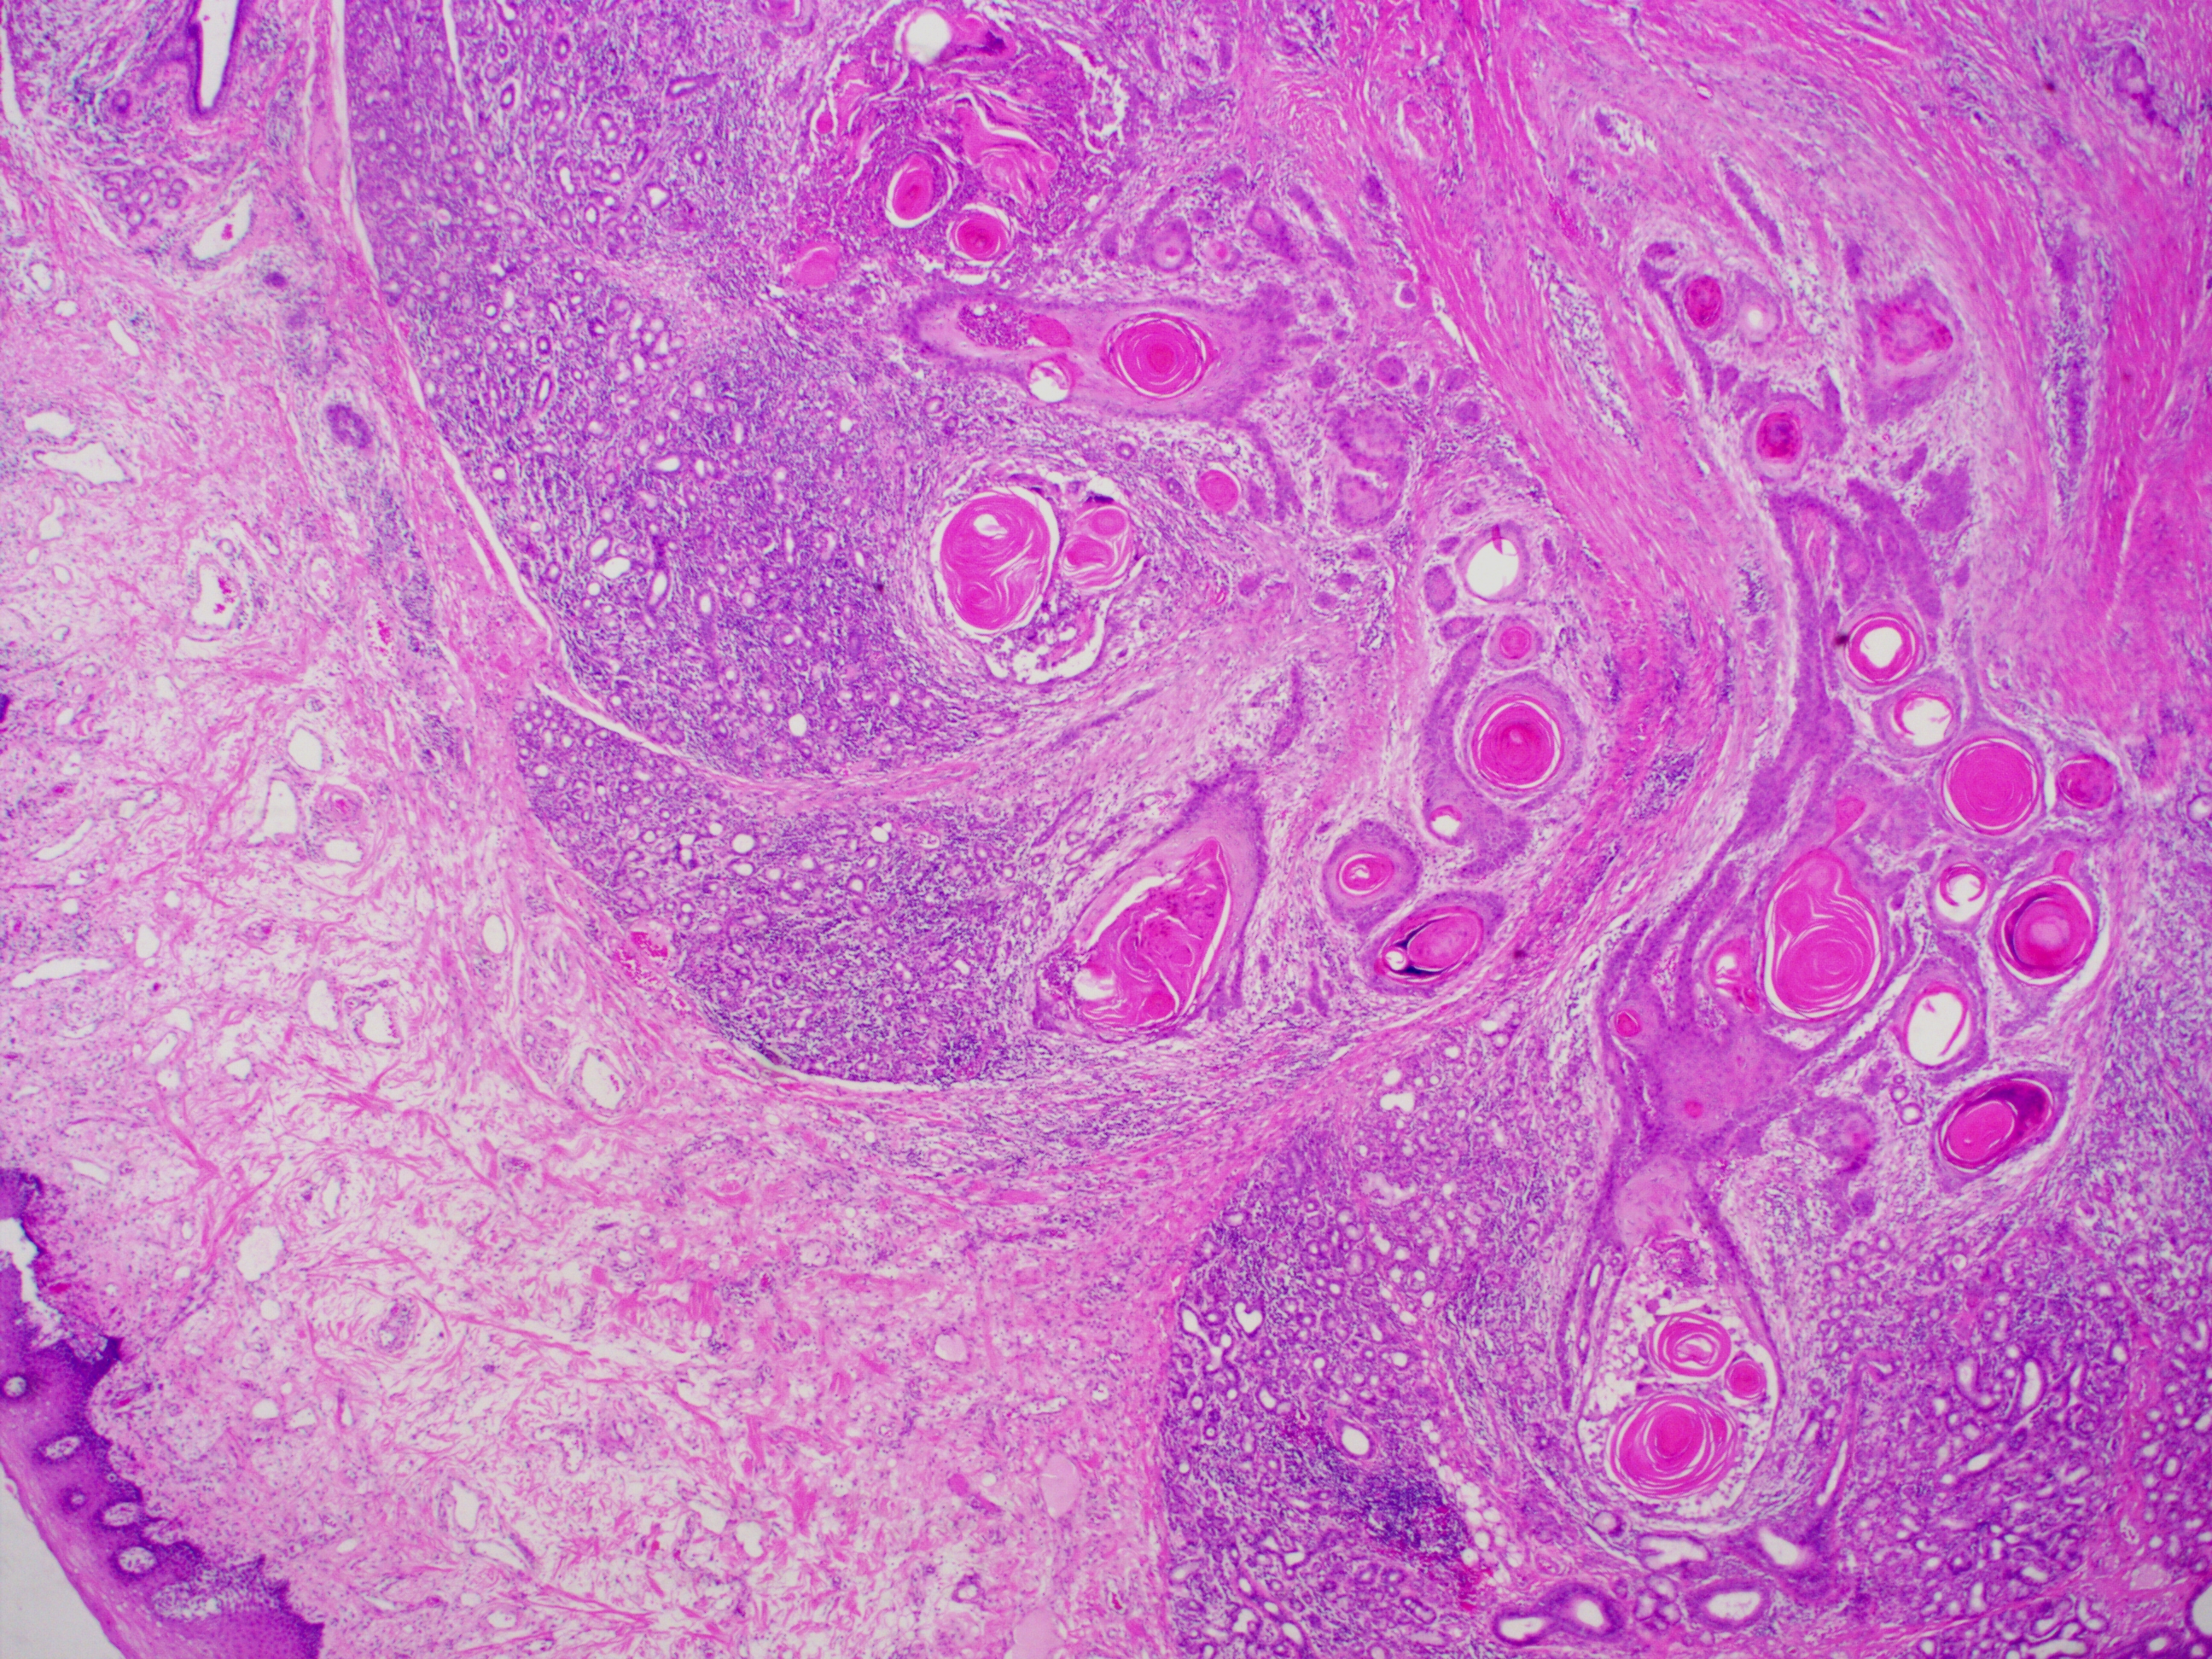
Figure 1. H&E, original magnification ×20.
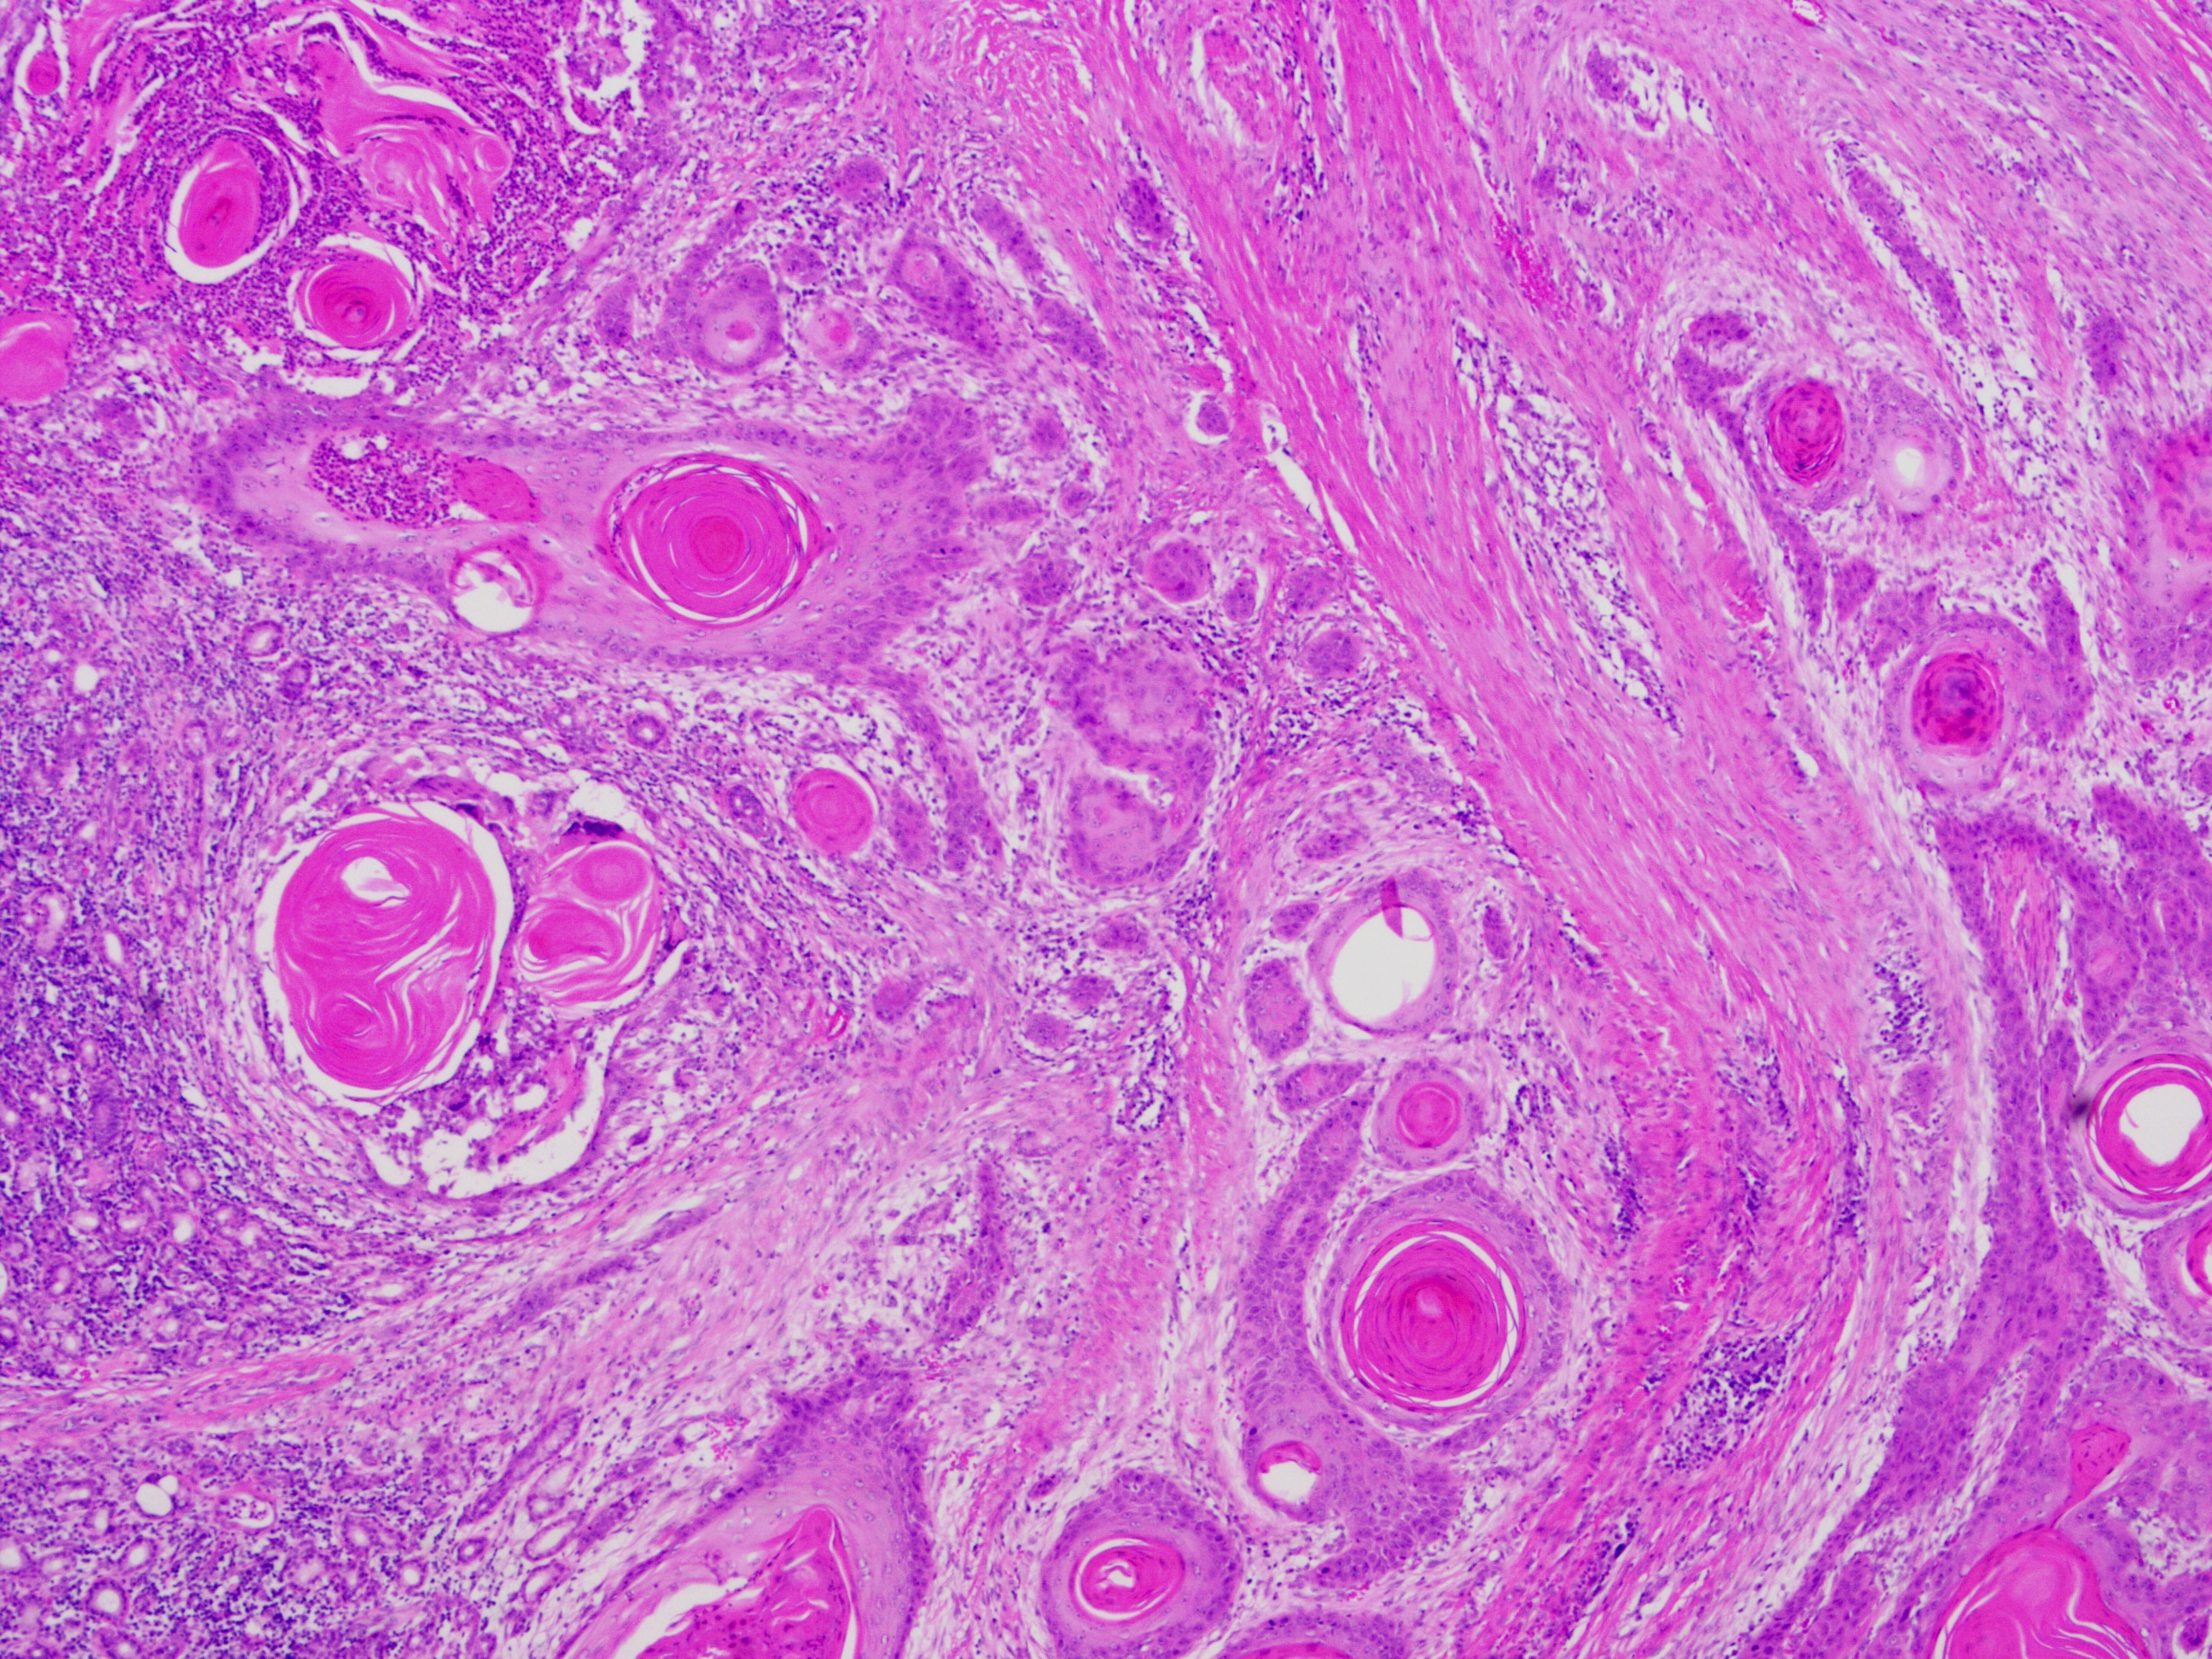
Figure 2. H&E, original magnification ×40.
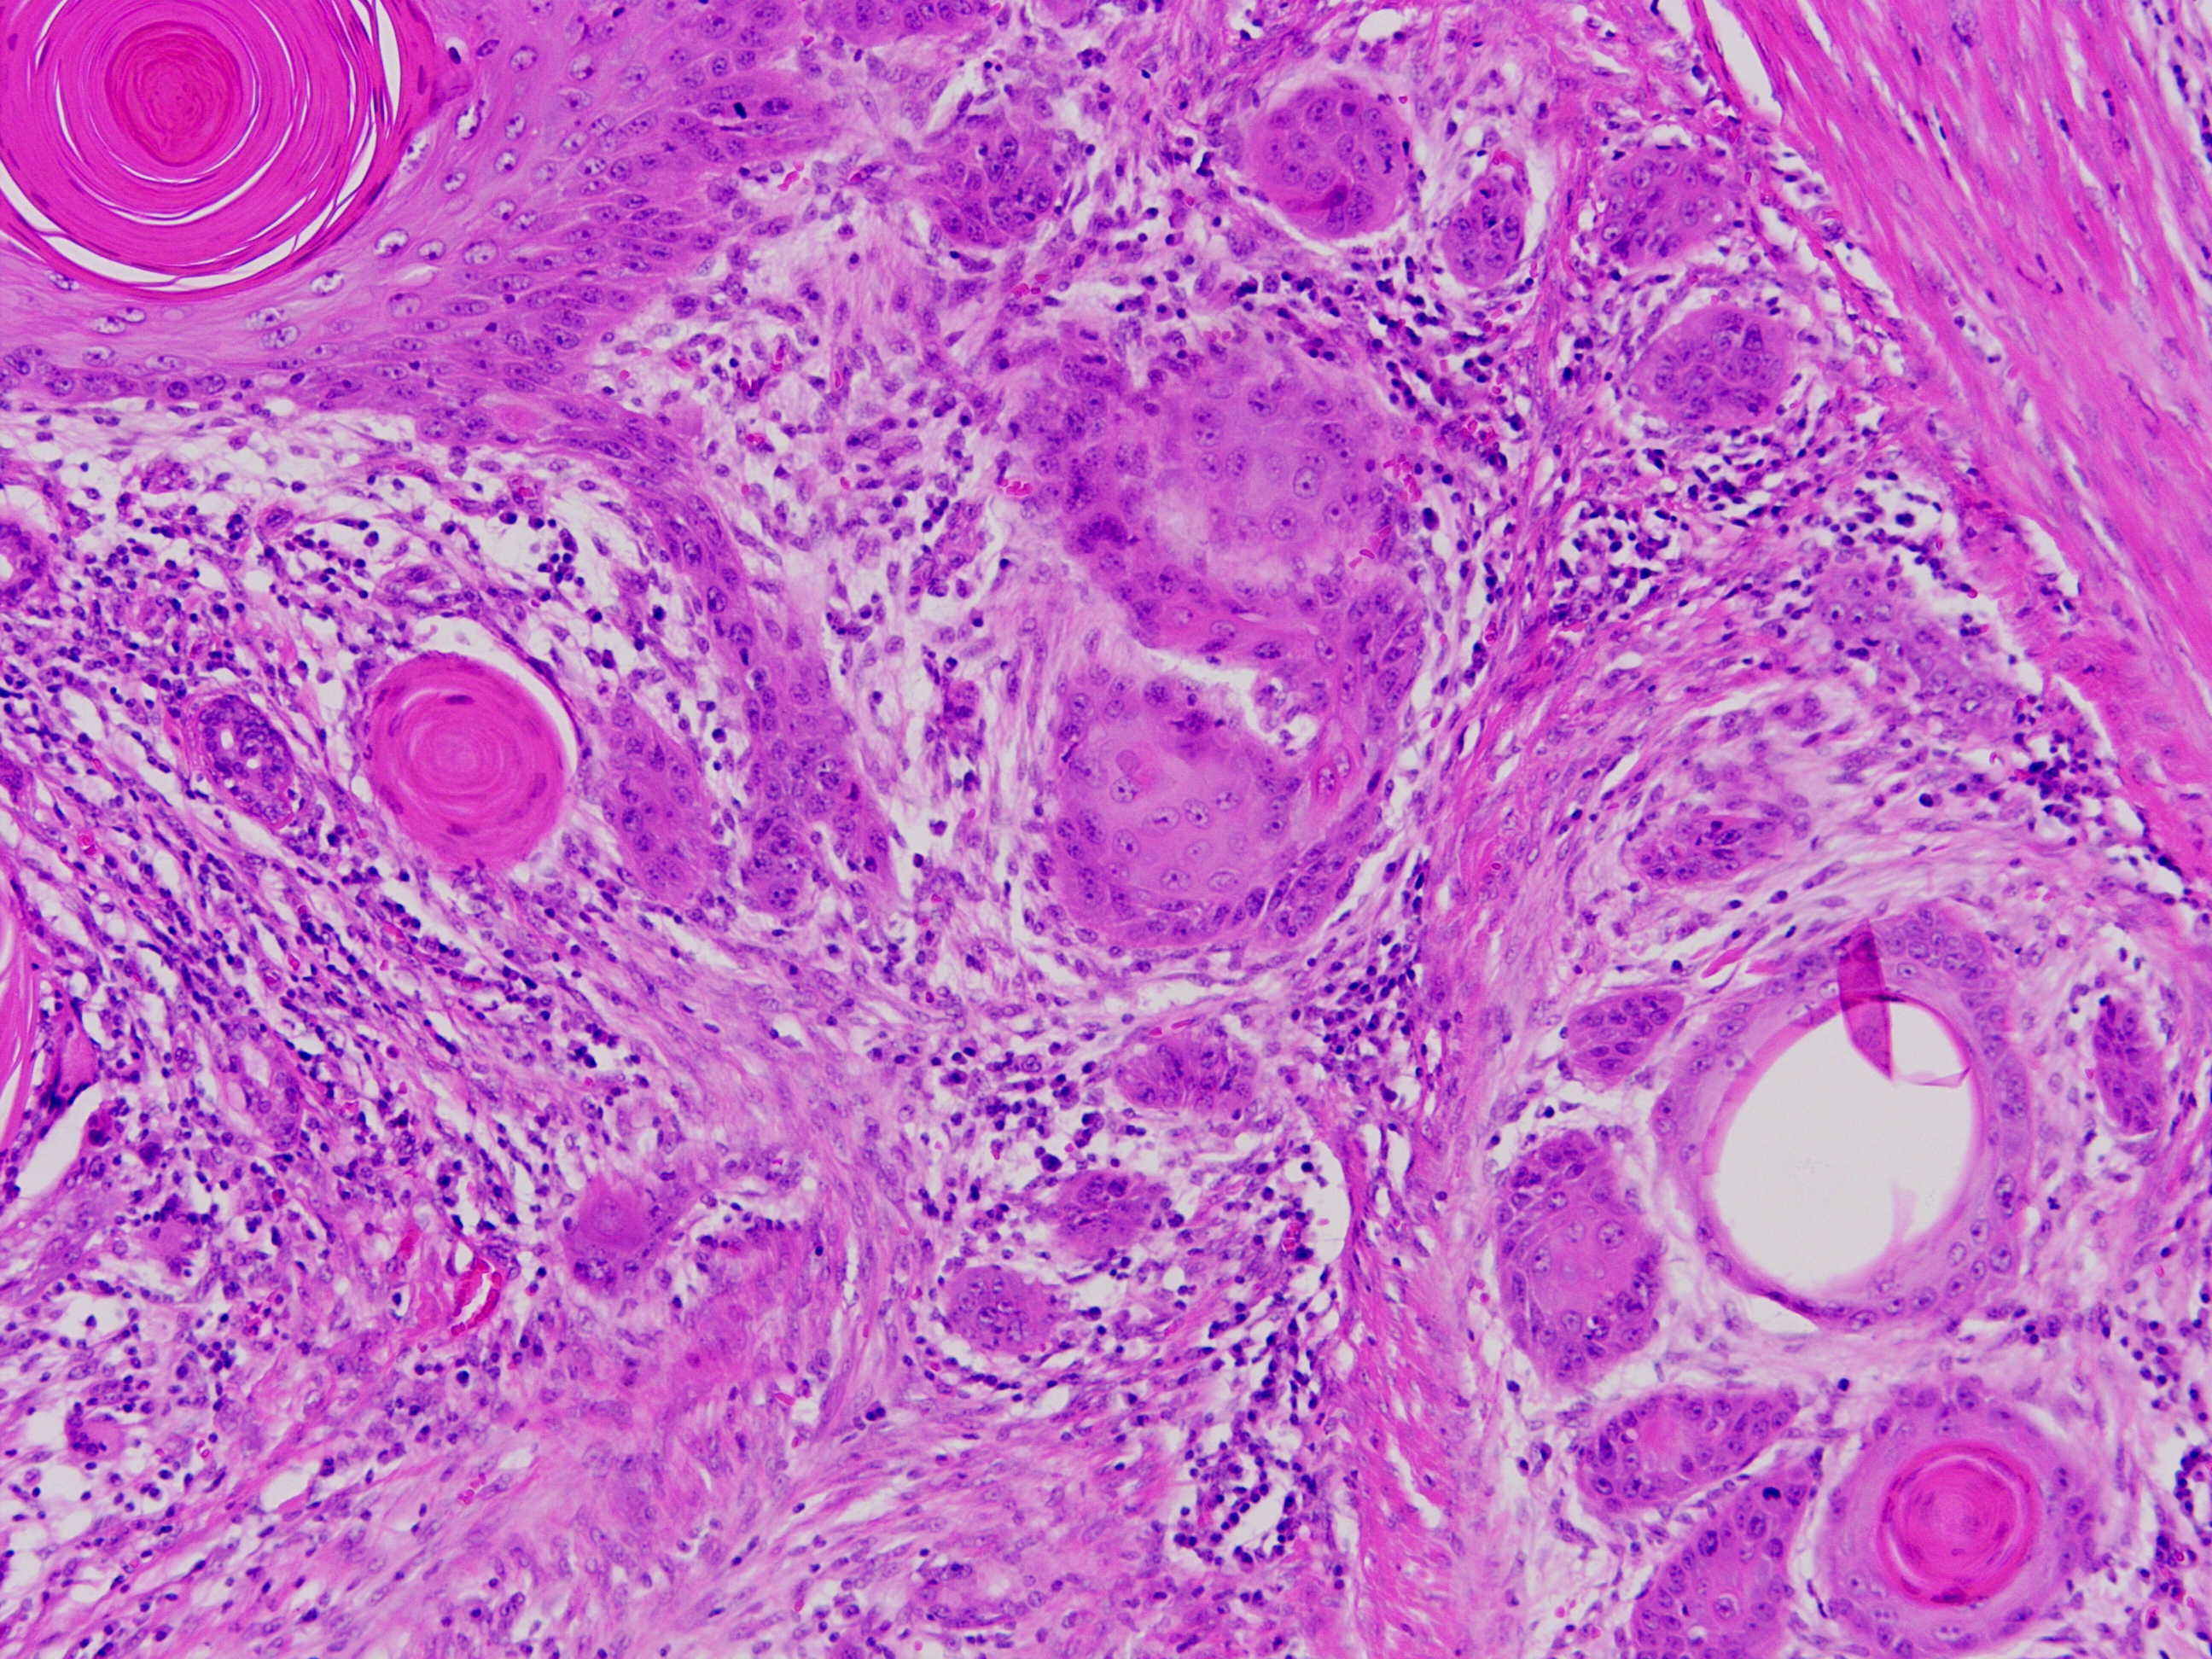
Figure 3. H&E, original magnification ×100.
H&E-stained tissue from a patient who had surgery for a lesion of the gingiva or jaw. The photos show the lesion.
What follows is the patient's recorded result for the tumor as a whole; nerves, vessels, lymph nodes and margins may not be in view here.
The diagnosis is oral squamous cell carcinoma, moderately differentiated. The record shows no vascular invasion, perineural invasion (PNI) or metastasis to head and neck lymph nodes. The resection margin was negative.